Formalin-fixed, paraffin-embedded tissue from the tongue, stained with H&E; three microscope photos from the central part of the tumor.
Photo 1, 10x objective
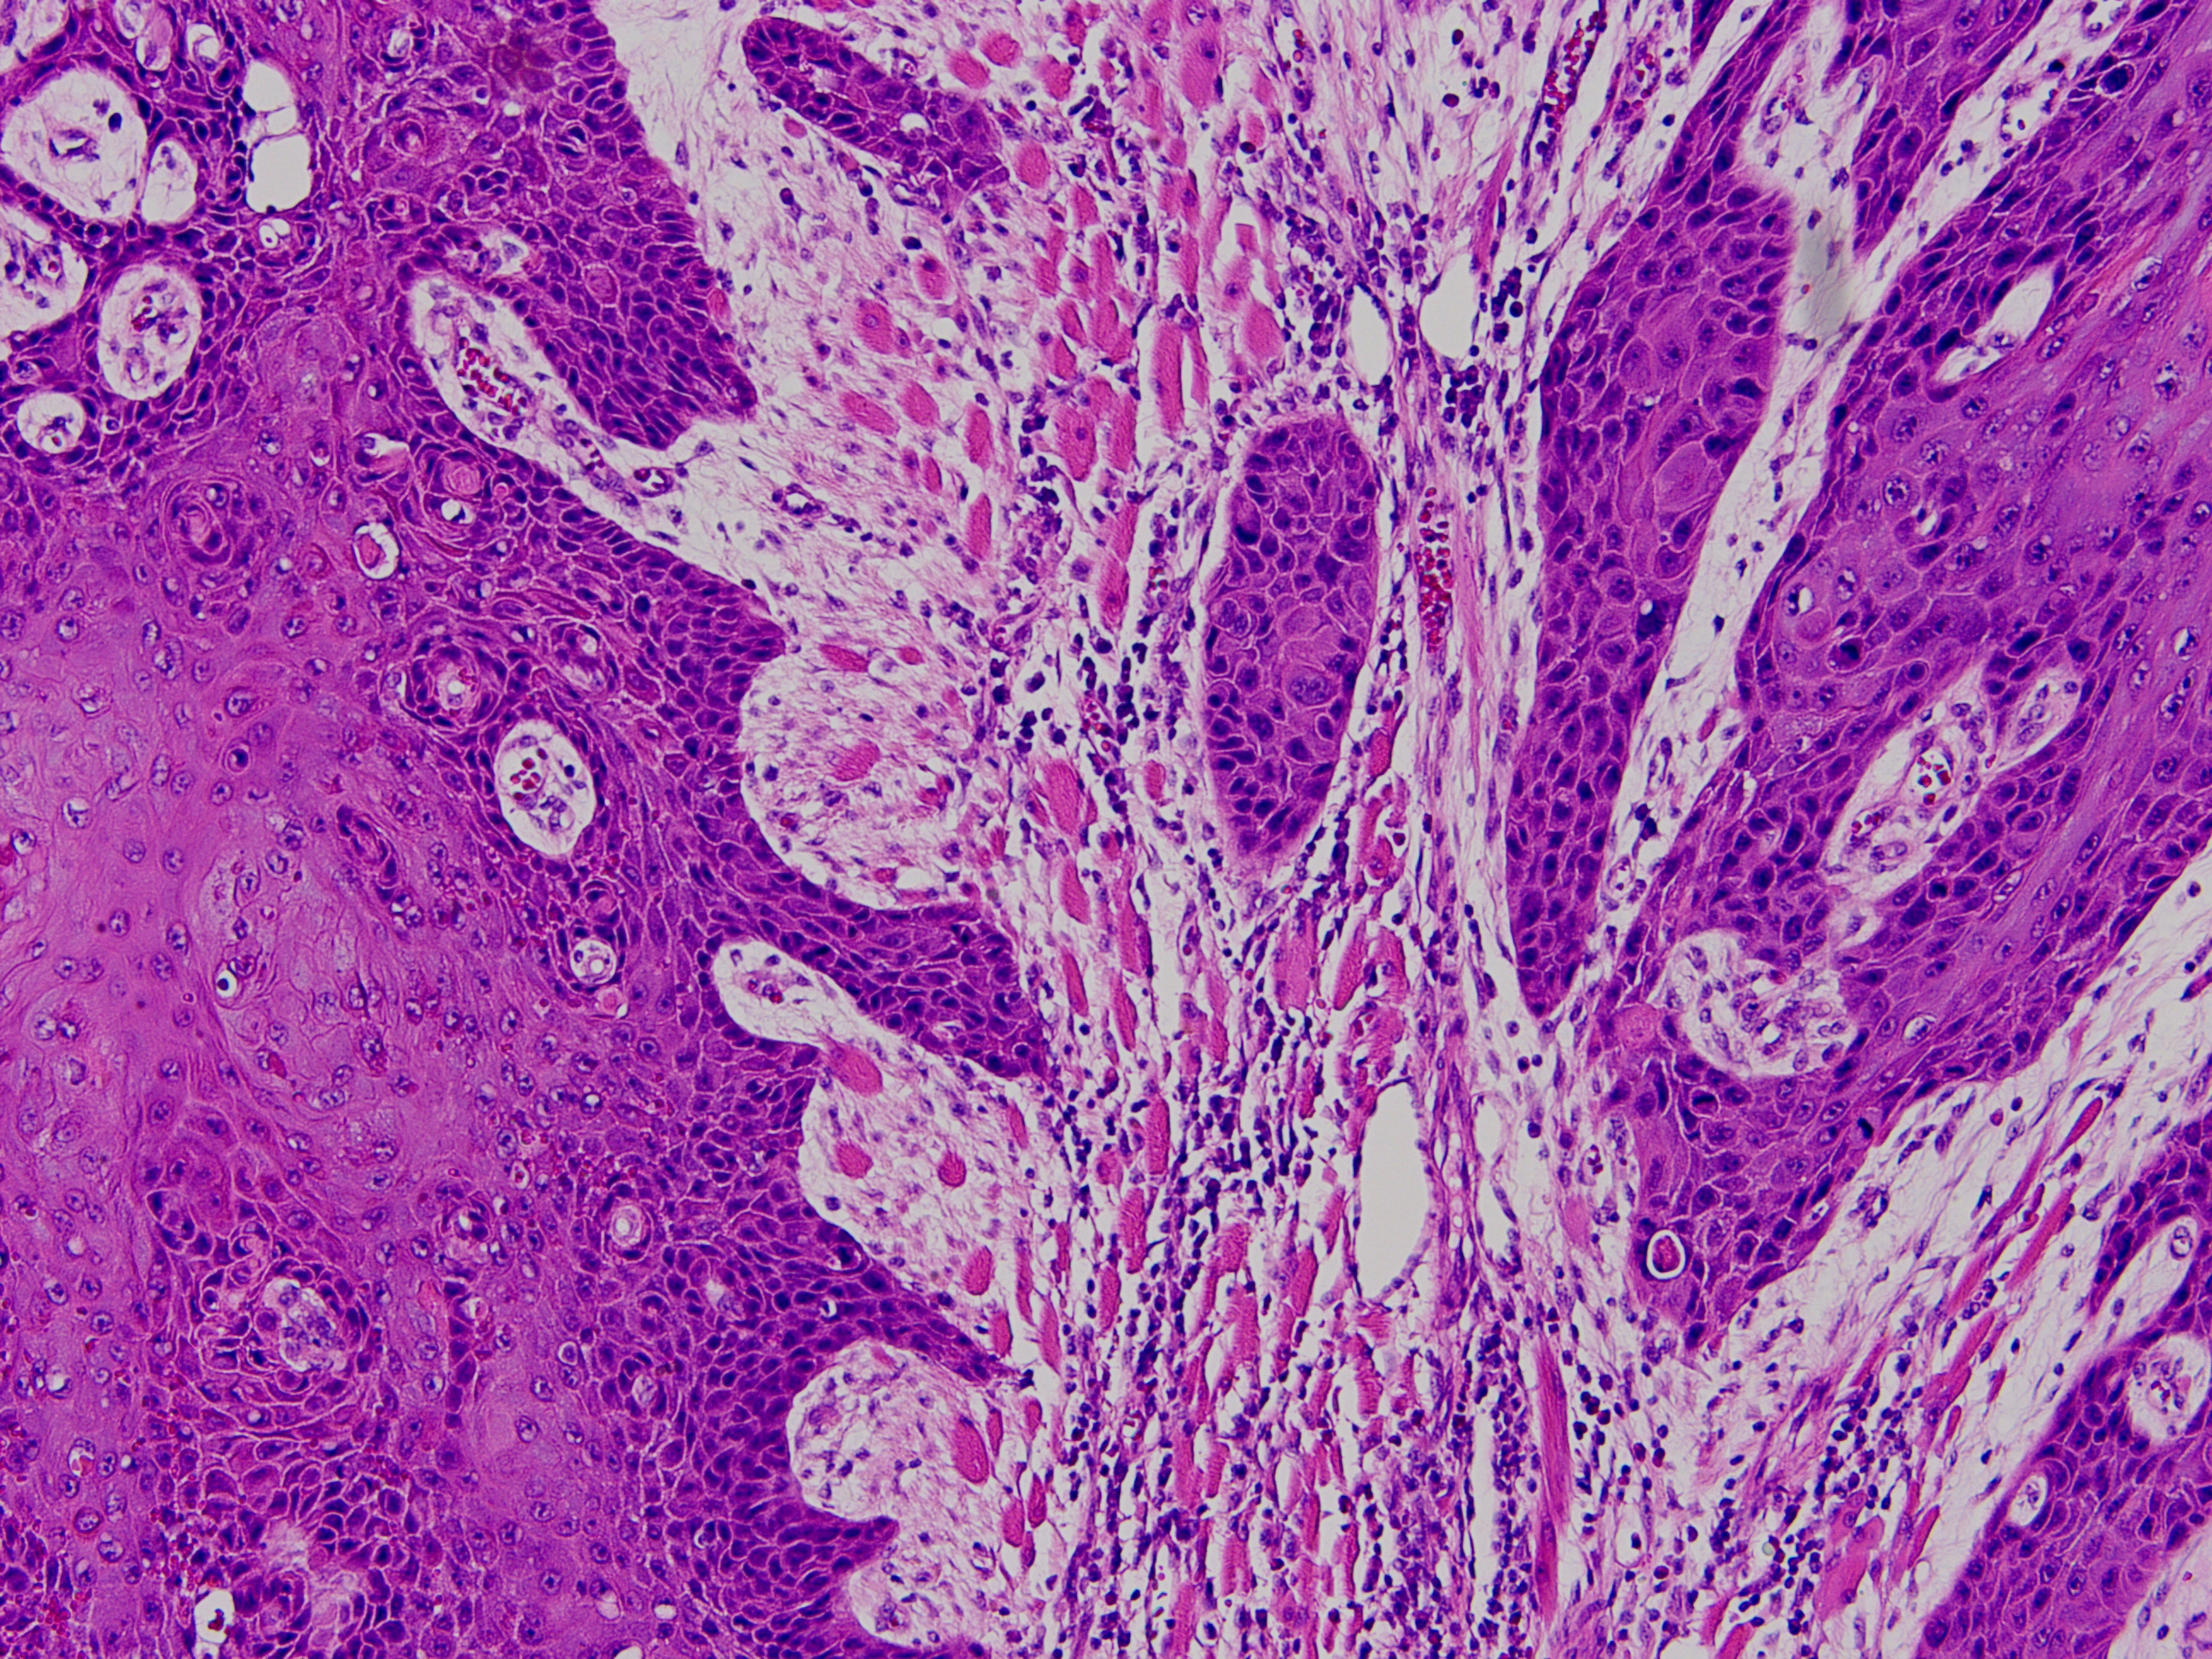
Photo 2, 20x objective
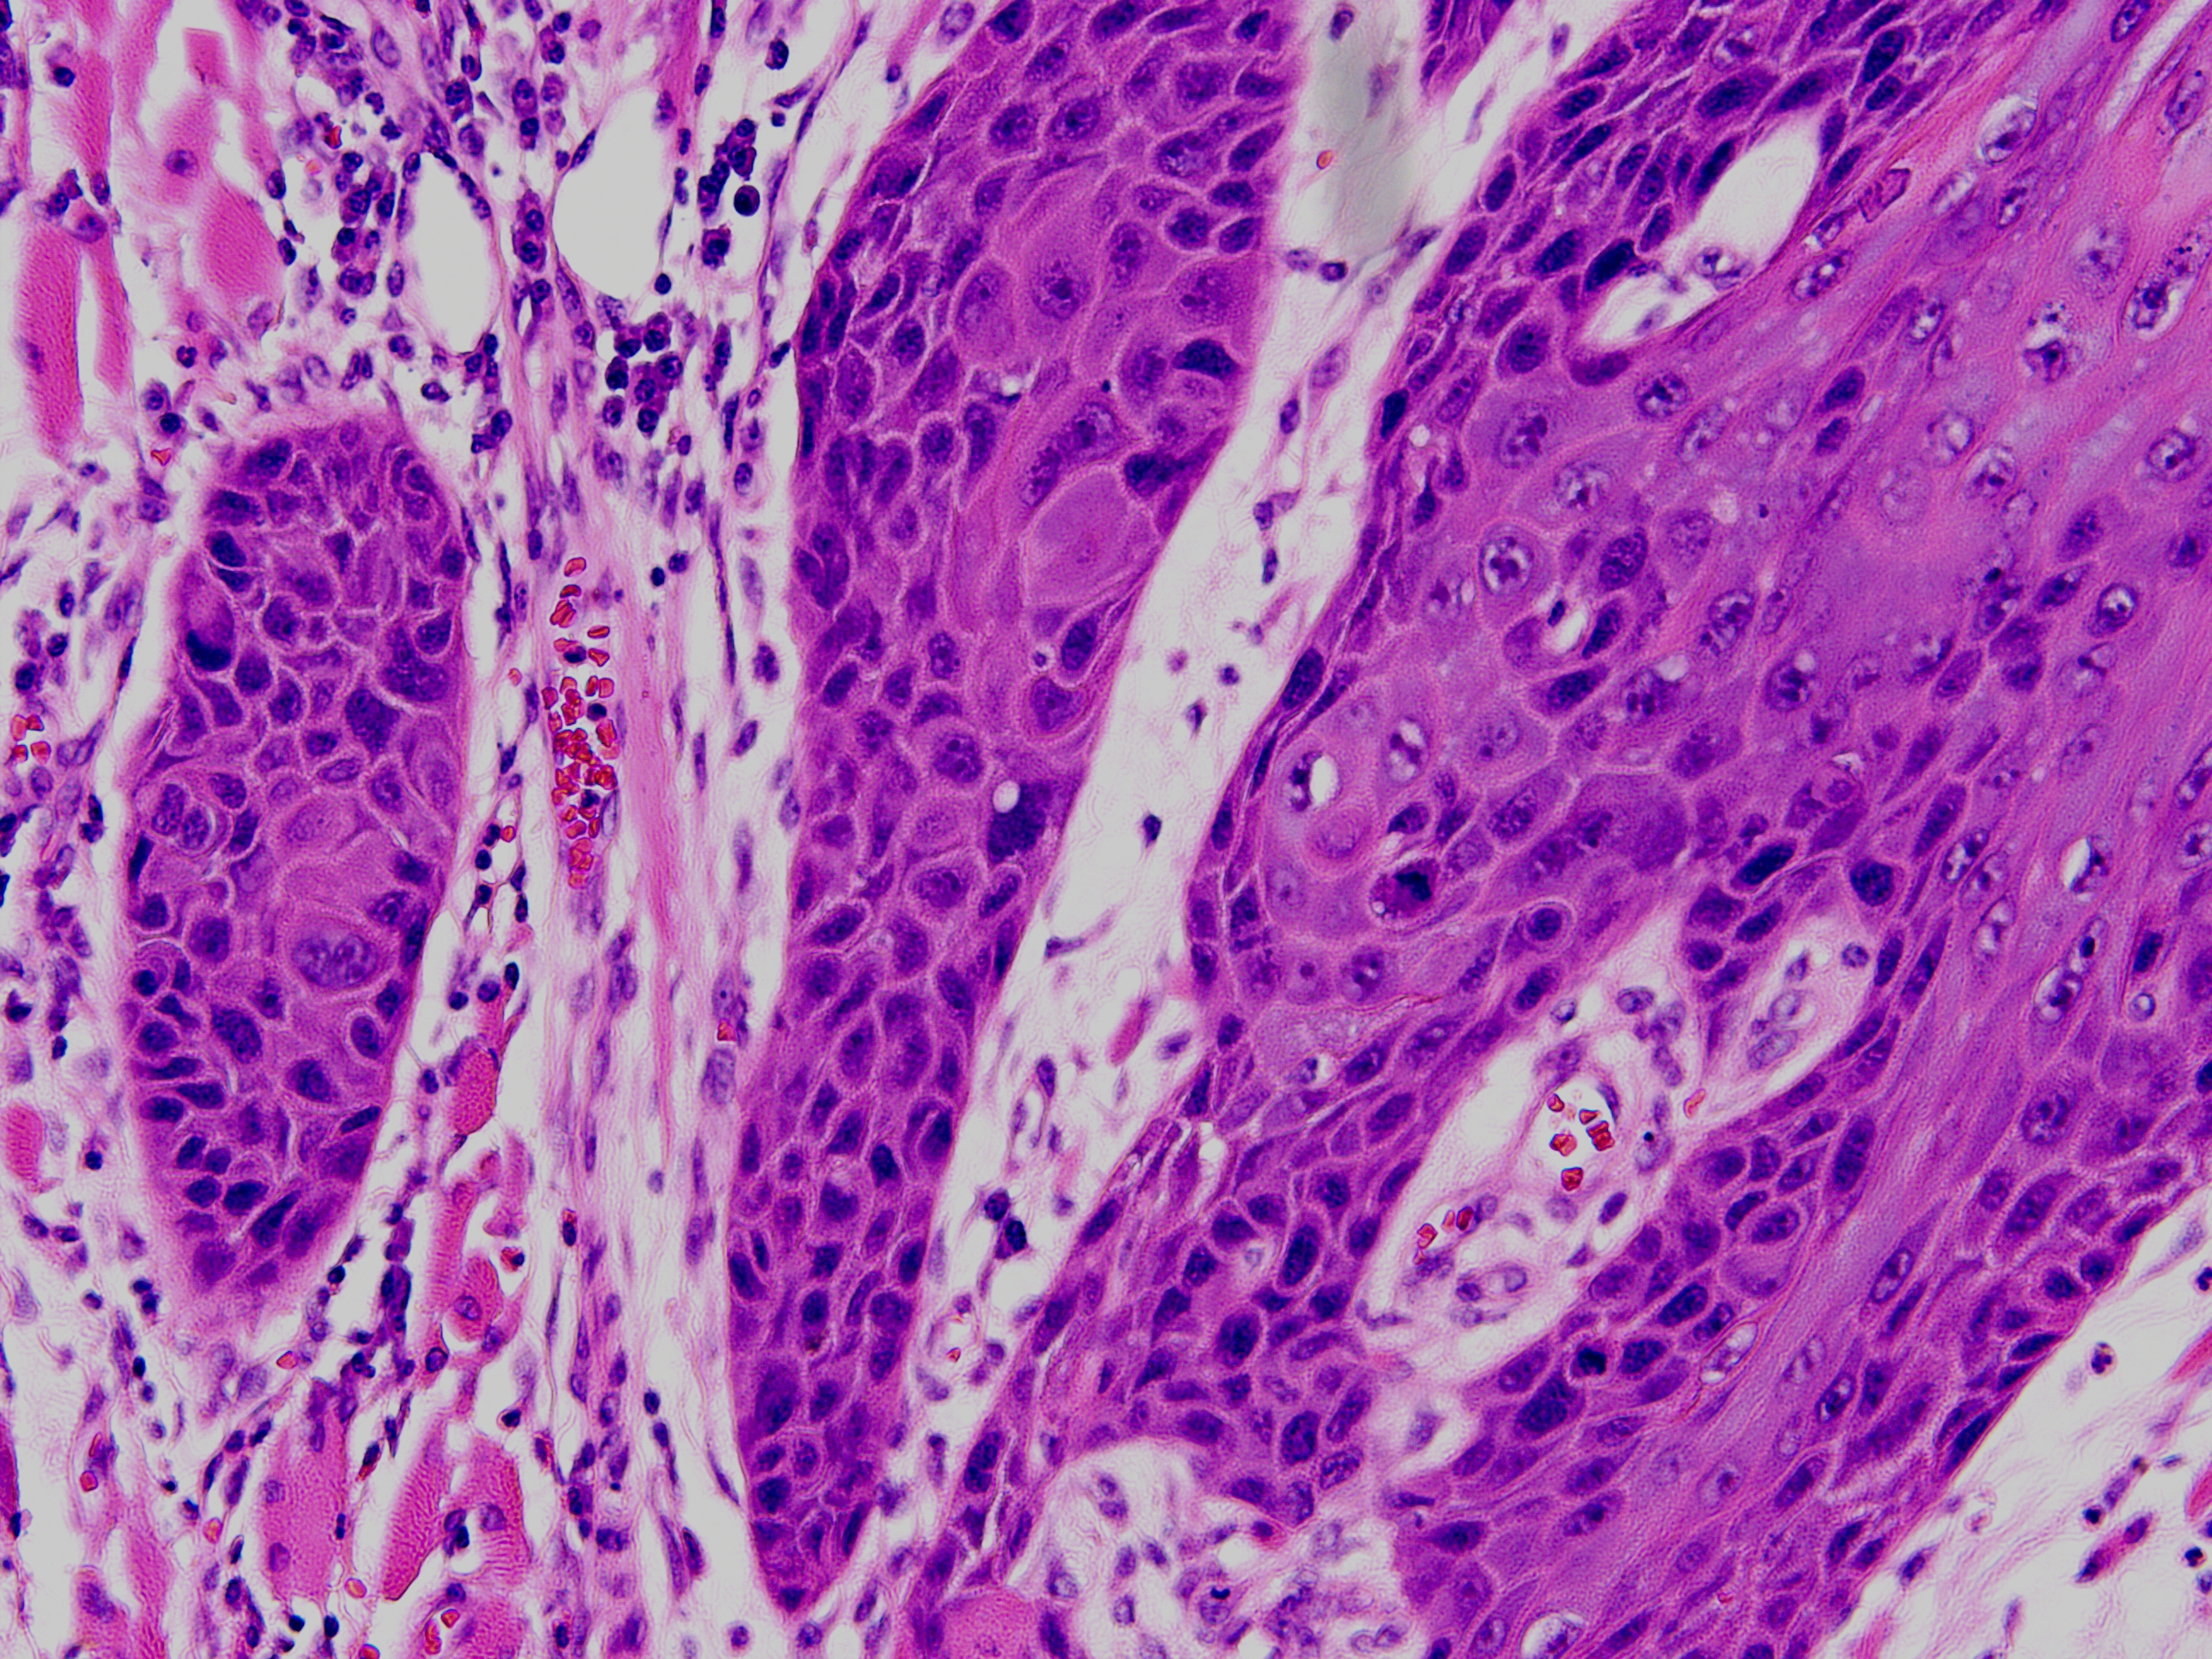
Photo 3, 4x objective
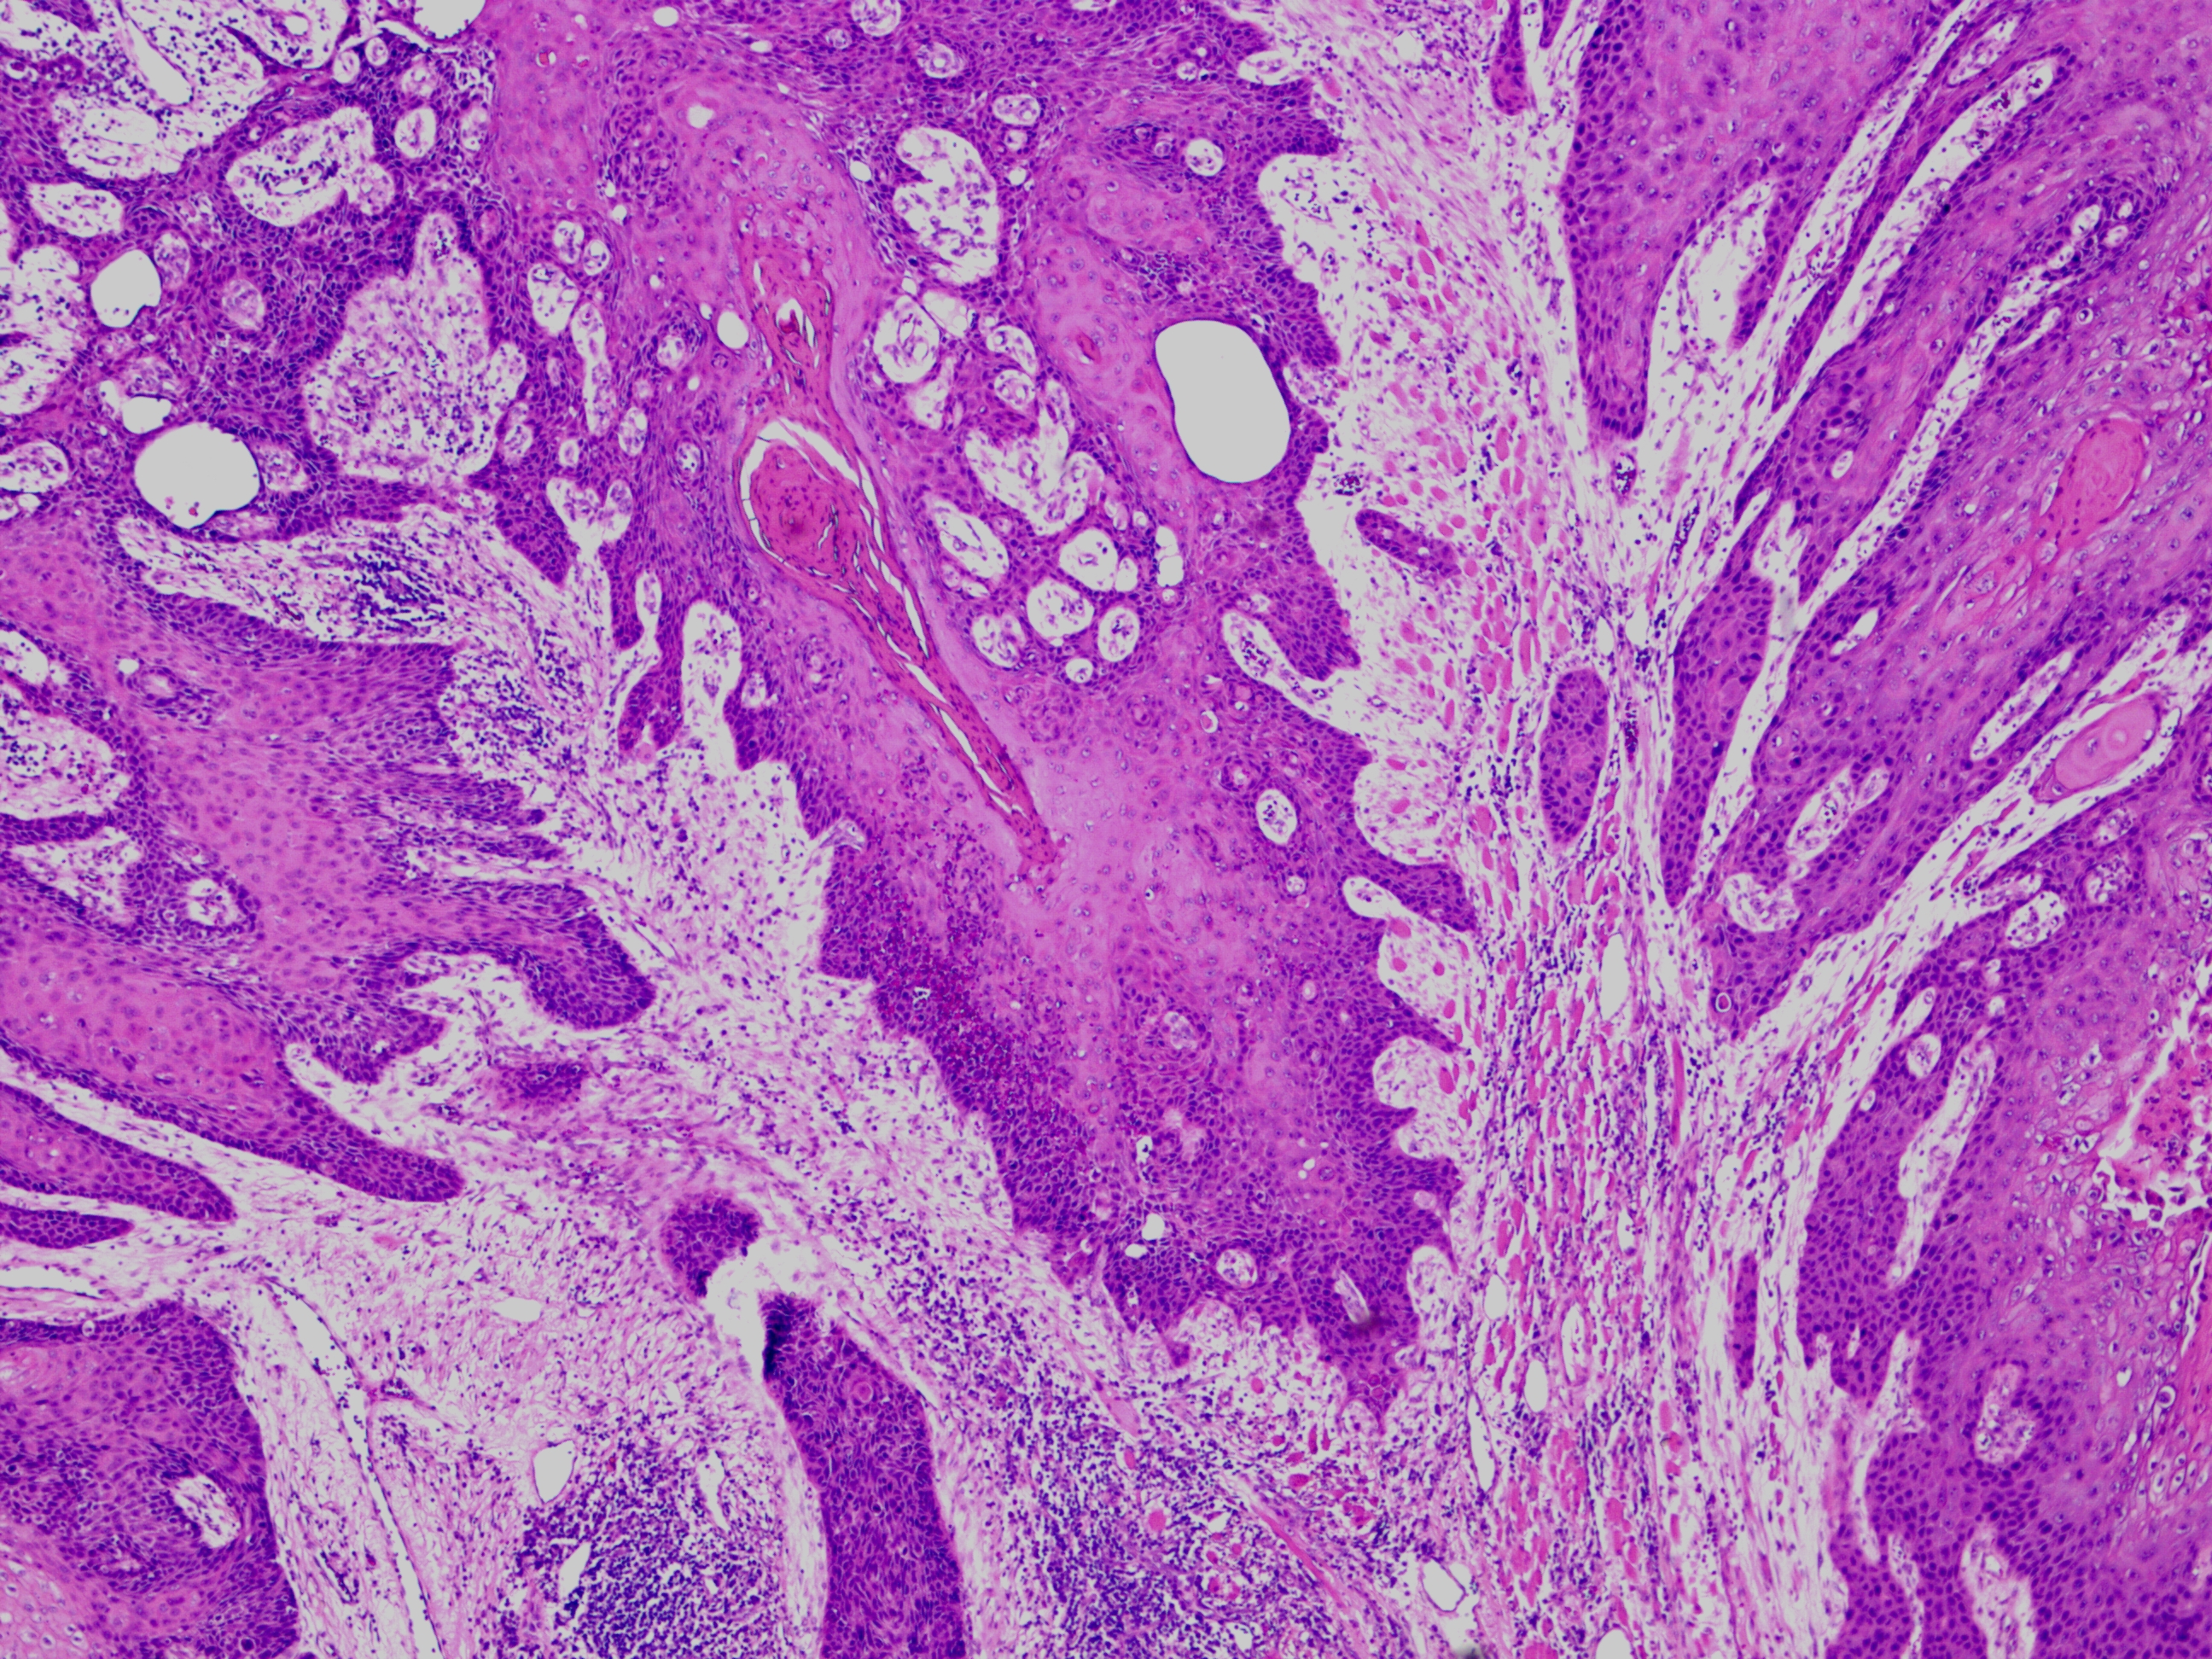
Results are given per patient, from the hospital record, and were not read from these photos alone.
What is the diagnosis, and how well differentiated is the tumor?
Squamous cell carcinoma (SCC), moderately differentiated.
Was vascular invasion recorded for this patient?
No.
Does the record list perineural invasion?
No.
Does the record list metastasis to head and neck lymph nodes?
No.
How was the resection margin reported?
Negative.